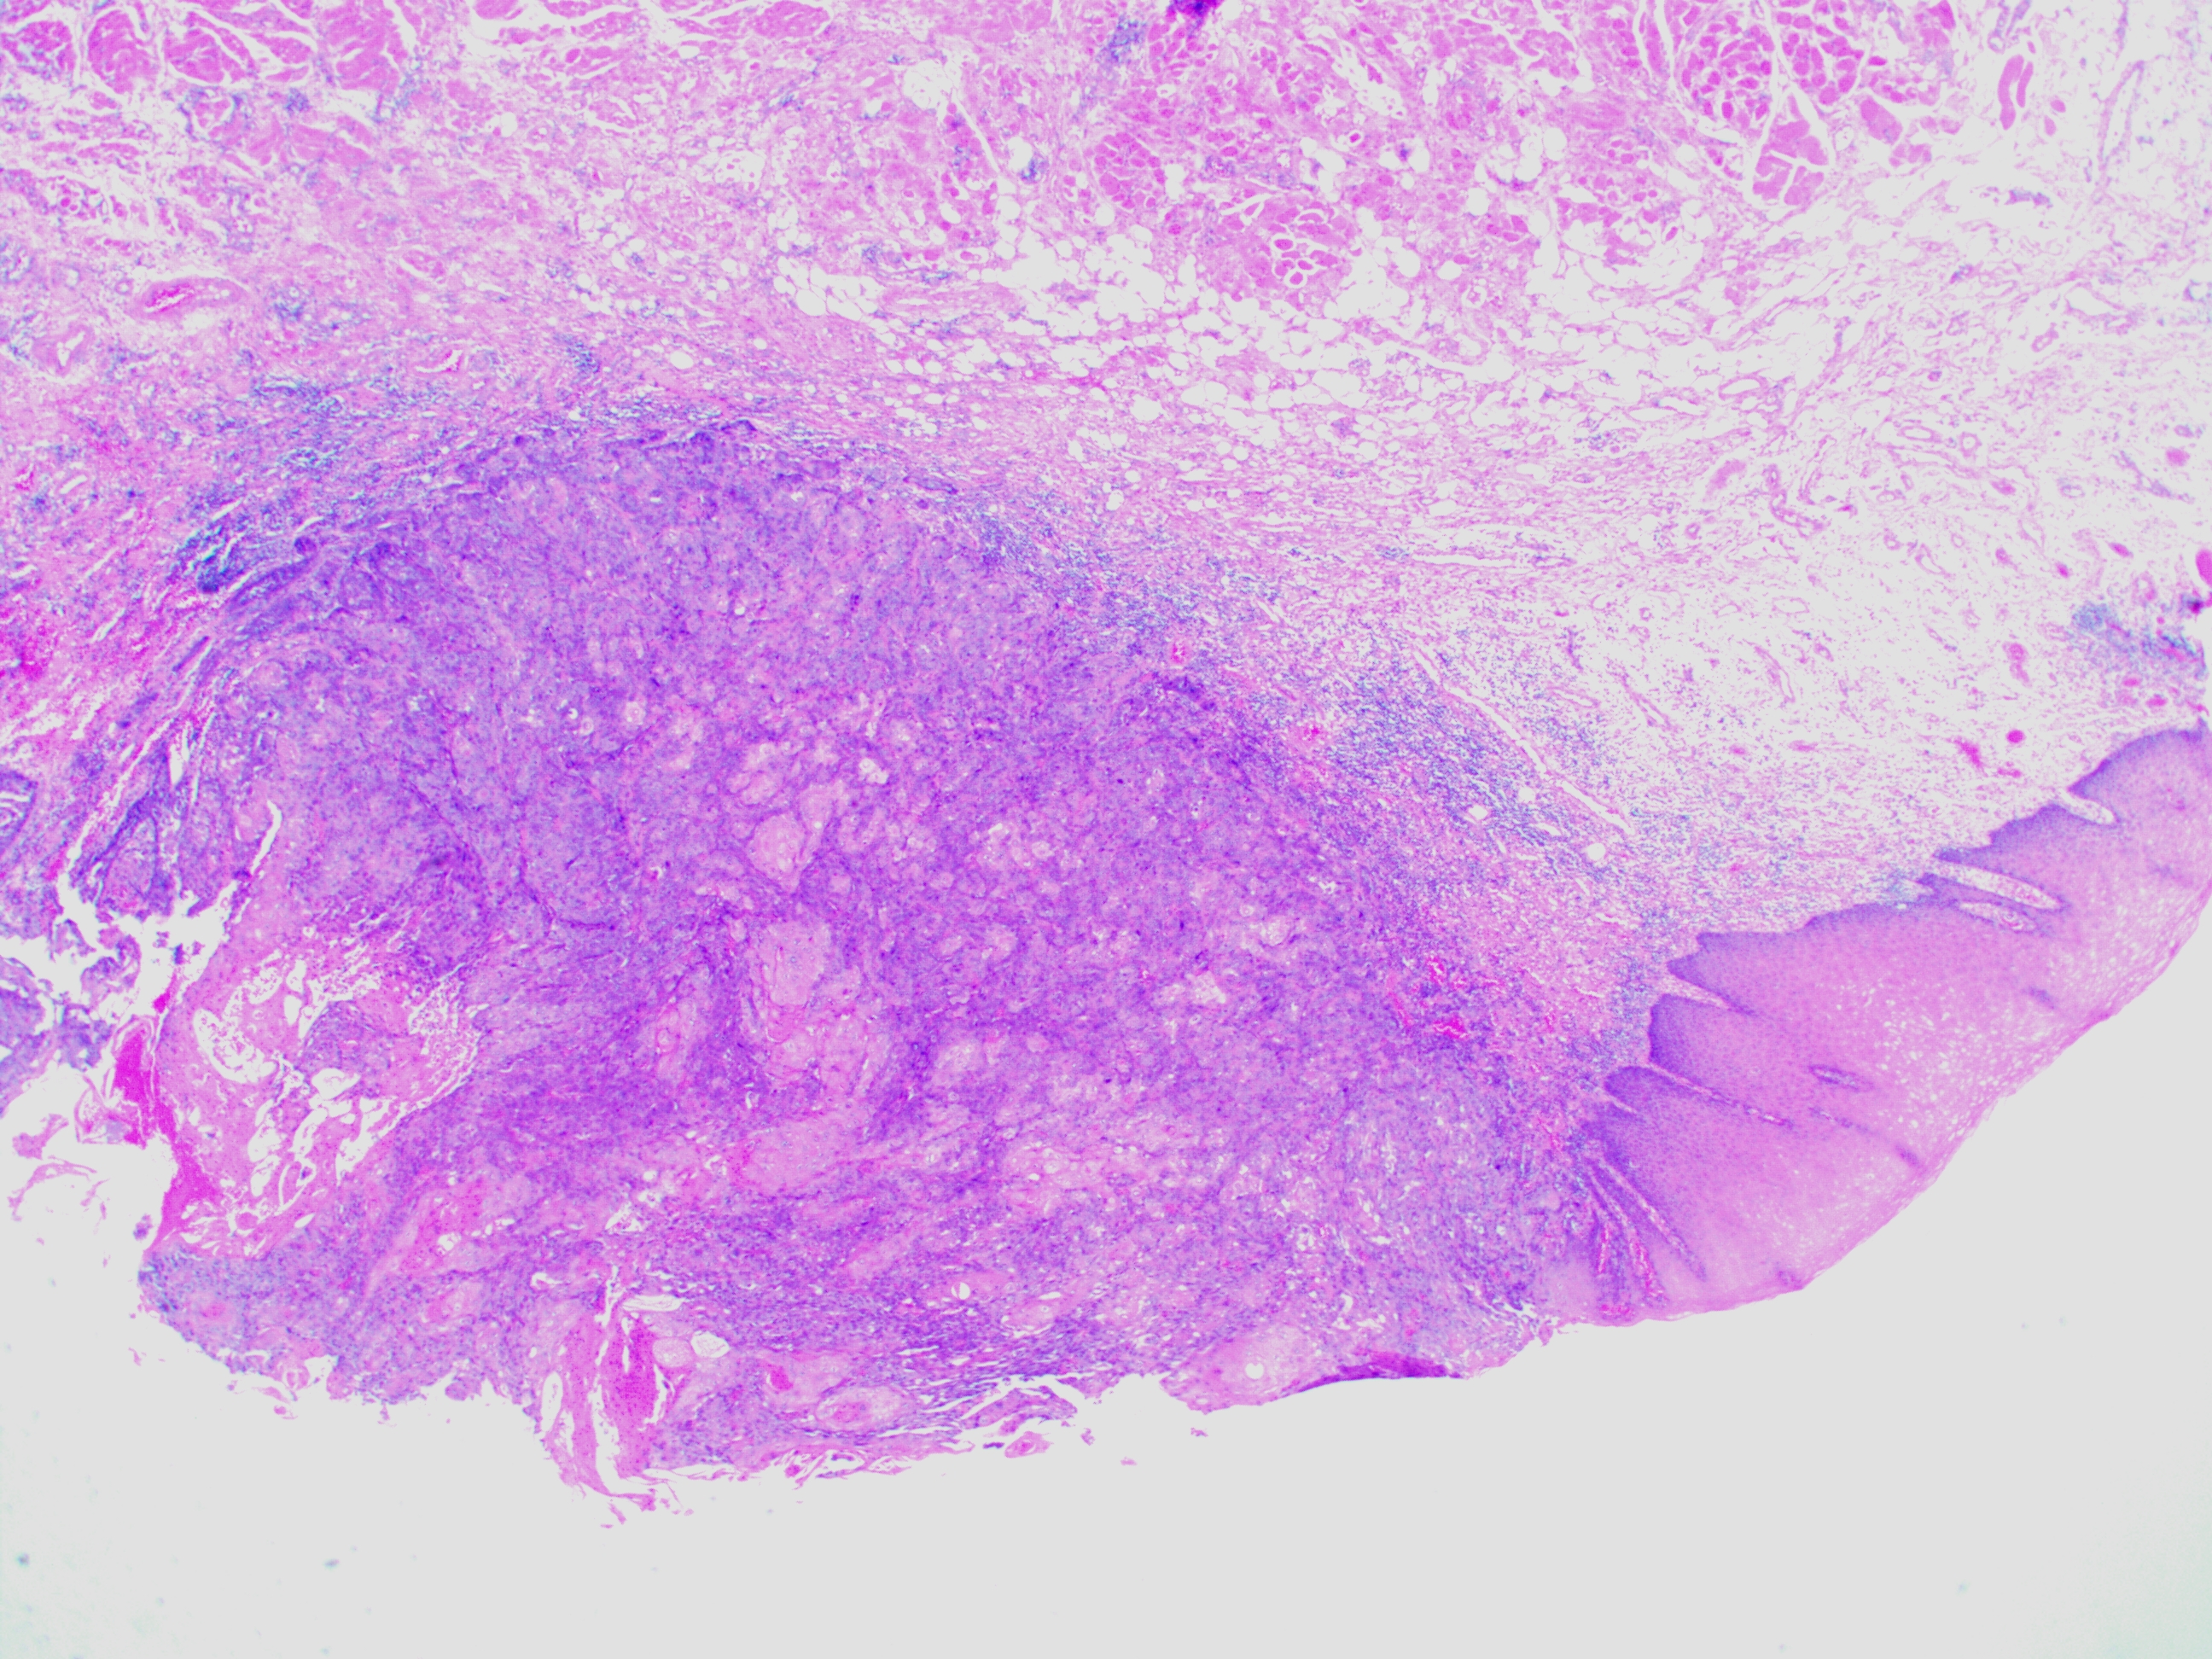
Above: total magnification 20×.
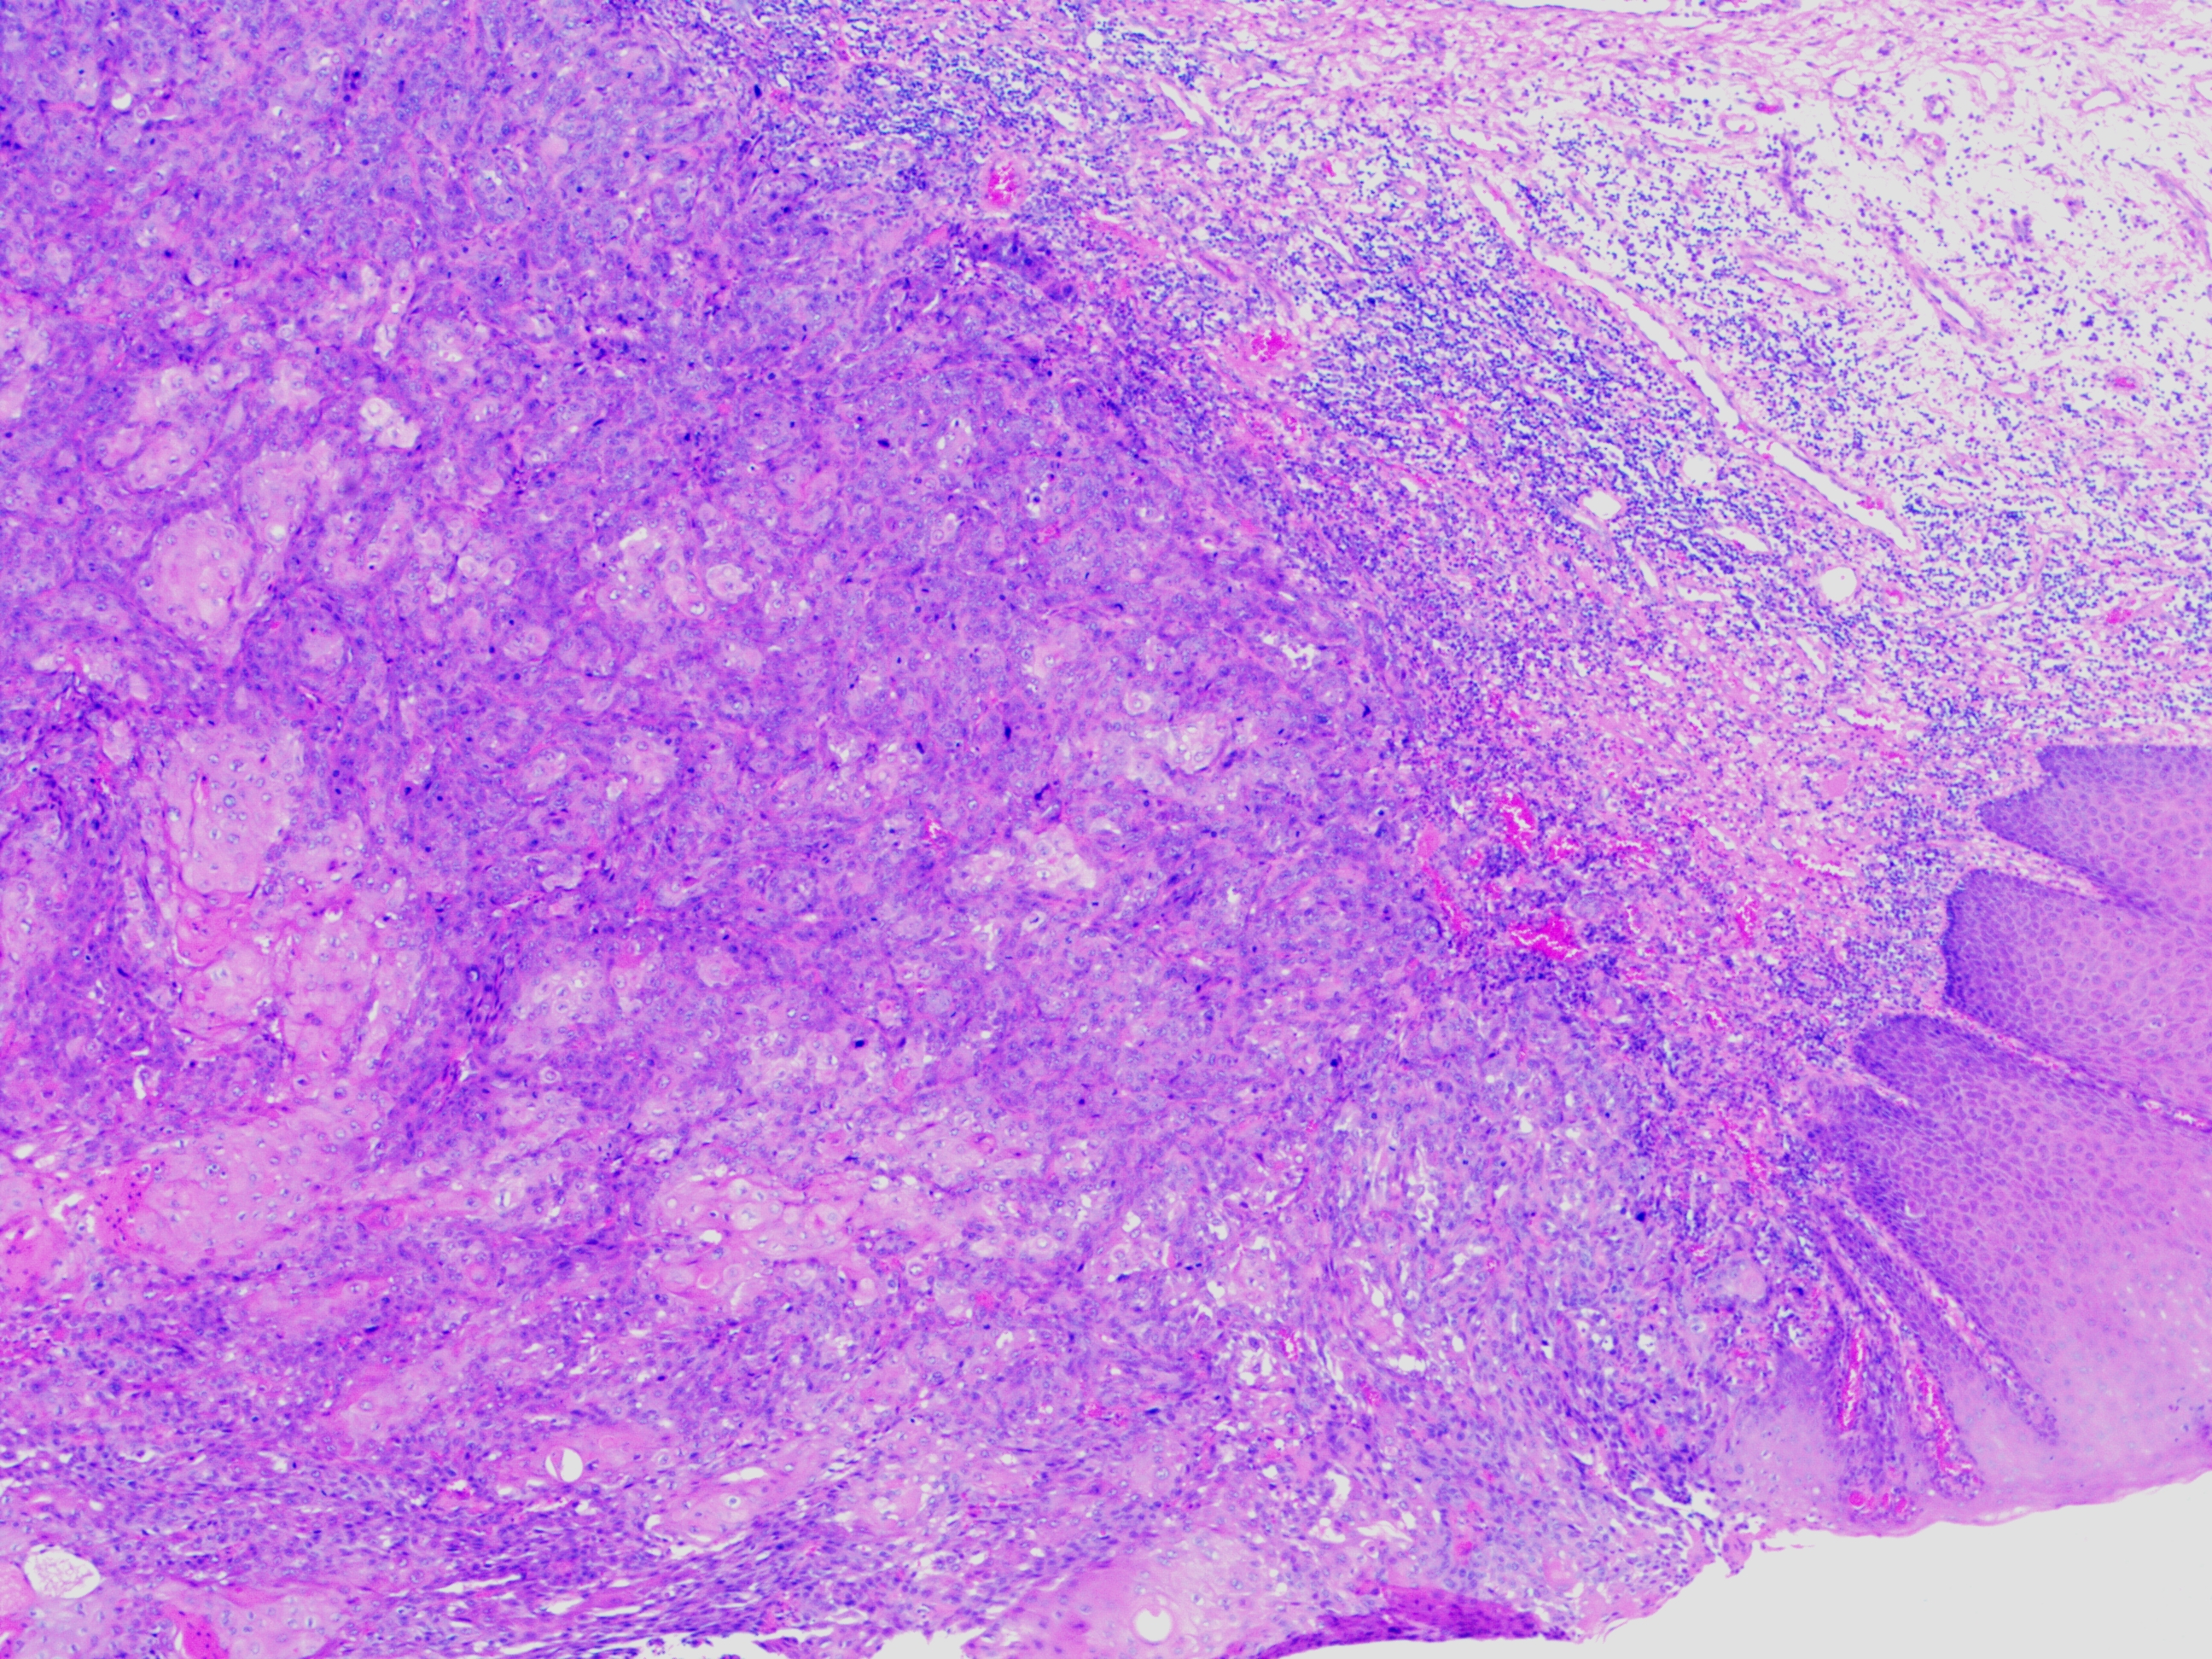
Above: total magnification 40×.
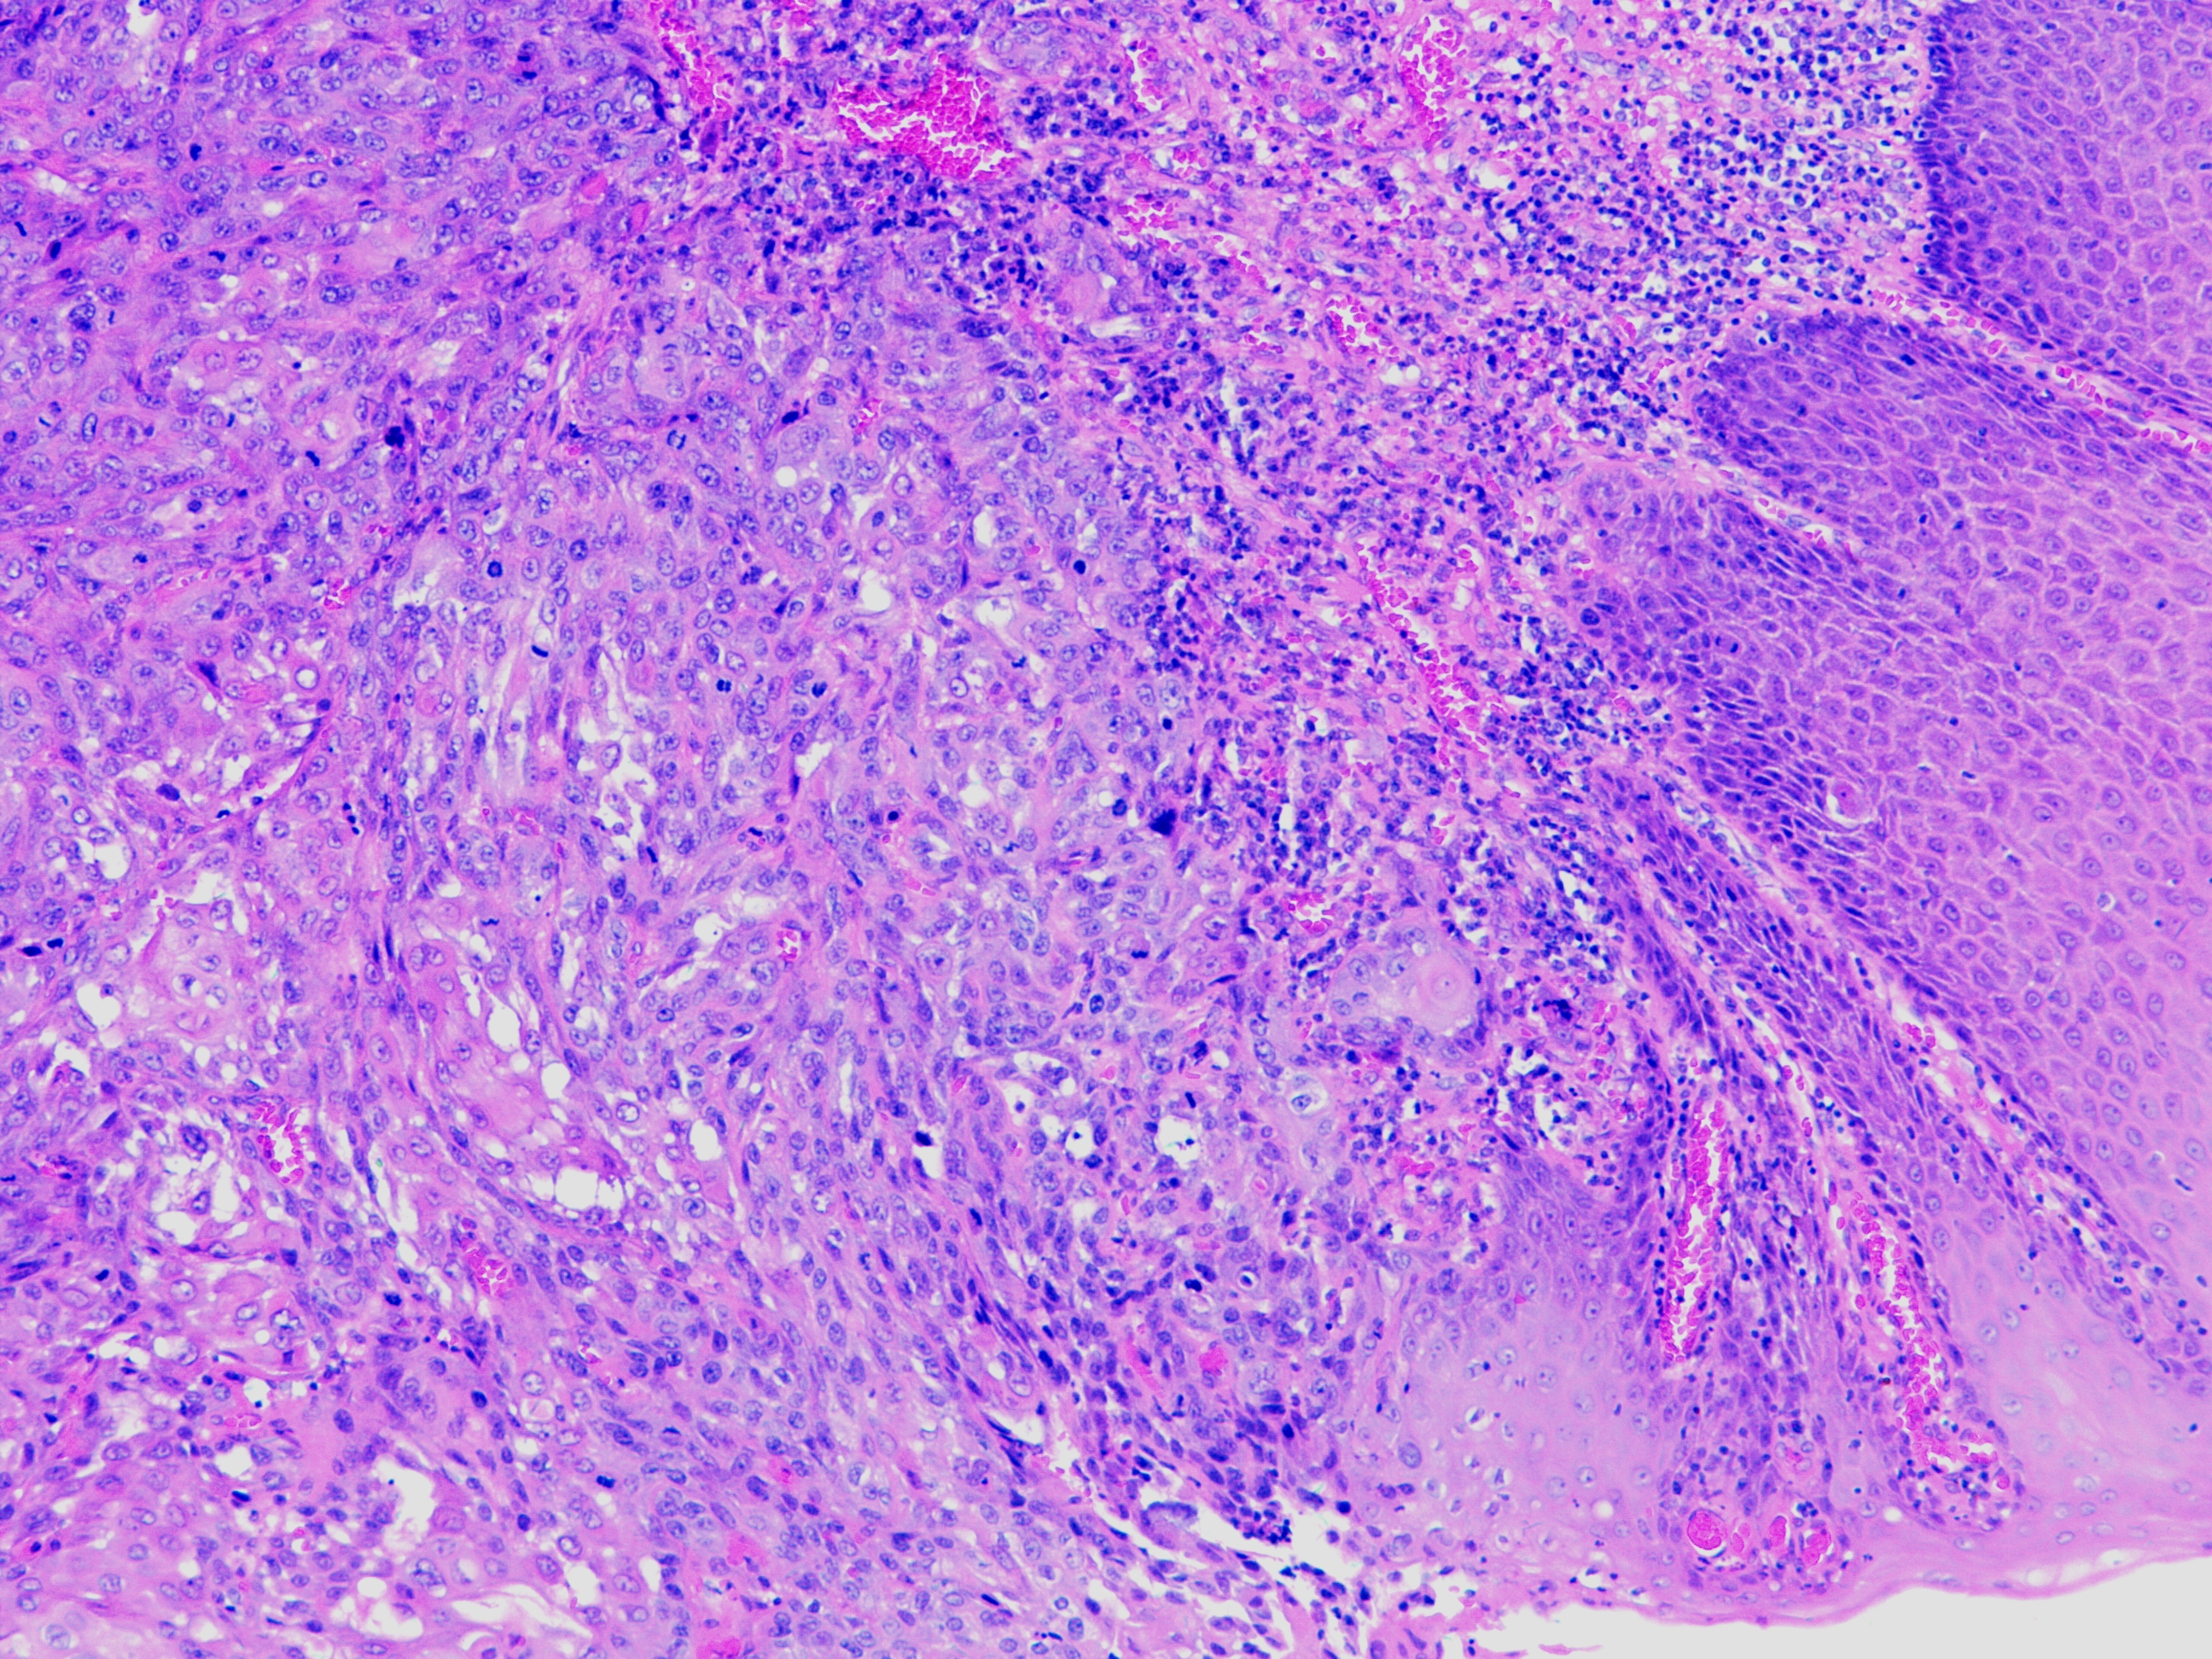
Above: total magnification 100×.
Histology of a lesion of the inner cheek (H&E). The pathologist photographed the lesion.
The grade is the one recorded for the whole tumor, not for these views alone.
The tumor was diagnosed as poorly differentiated squamous cell carcinoma (G3).